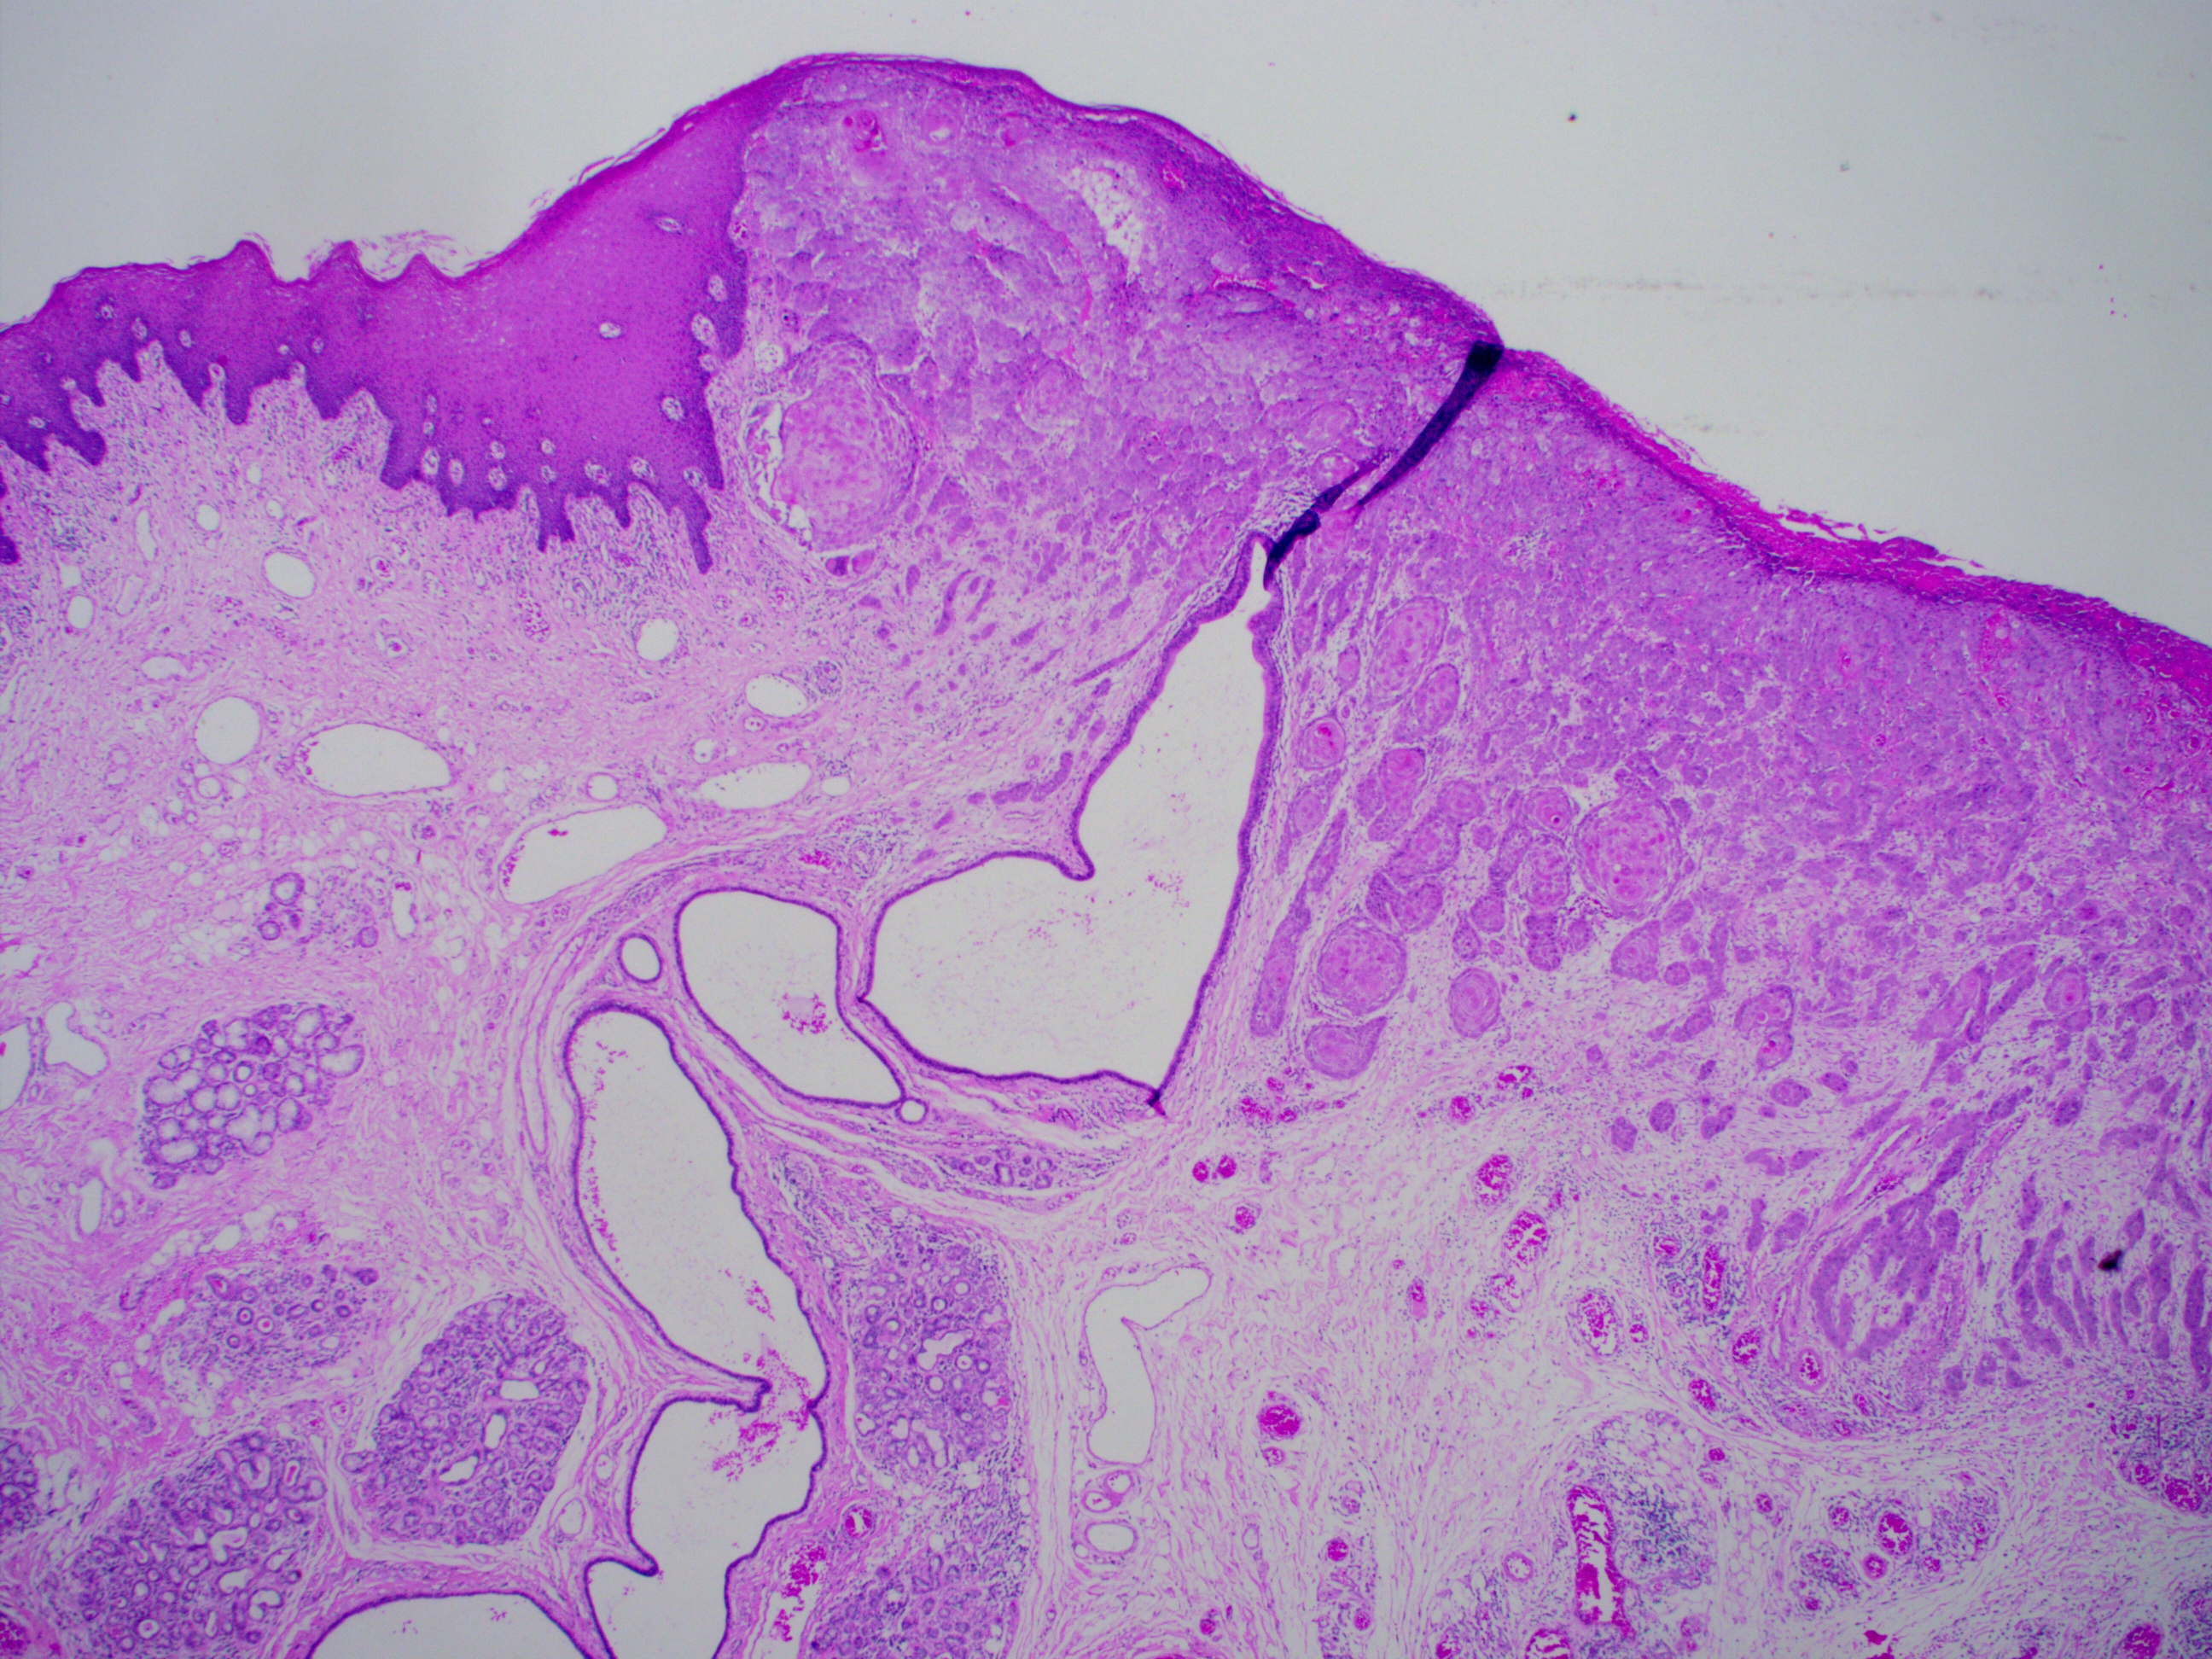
Image 1: H&E stain, original magnification x20.
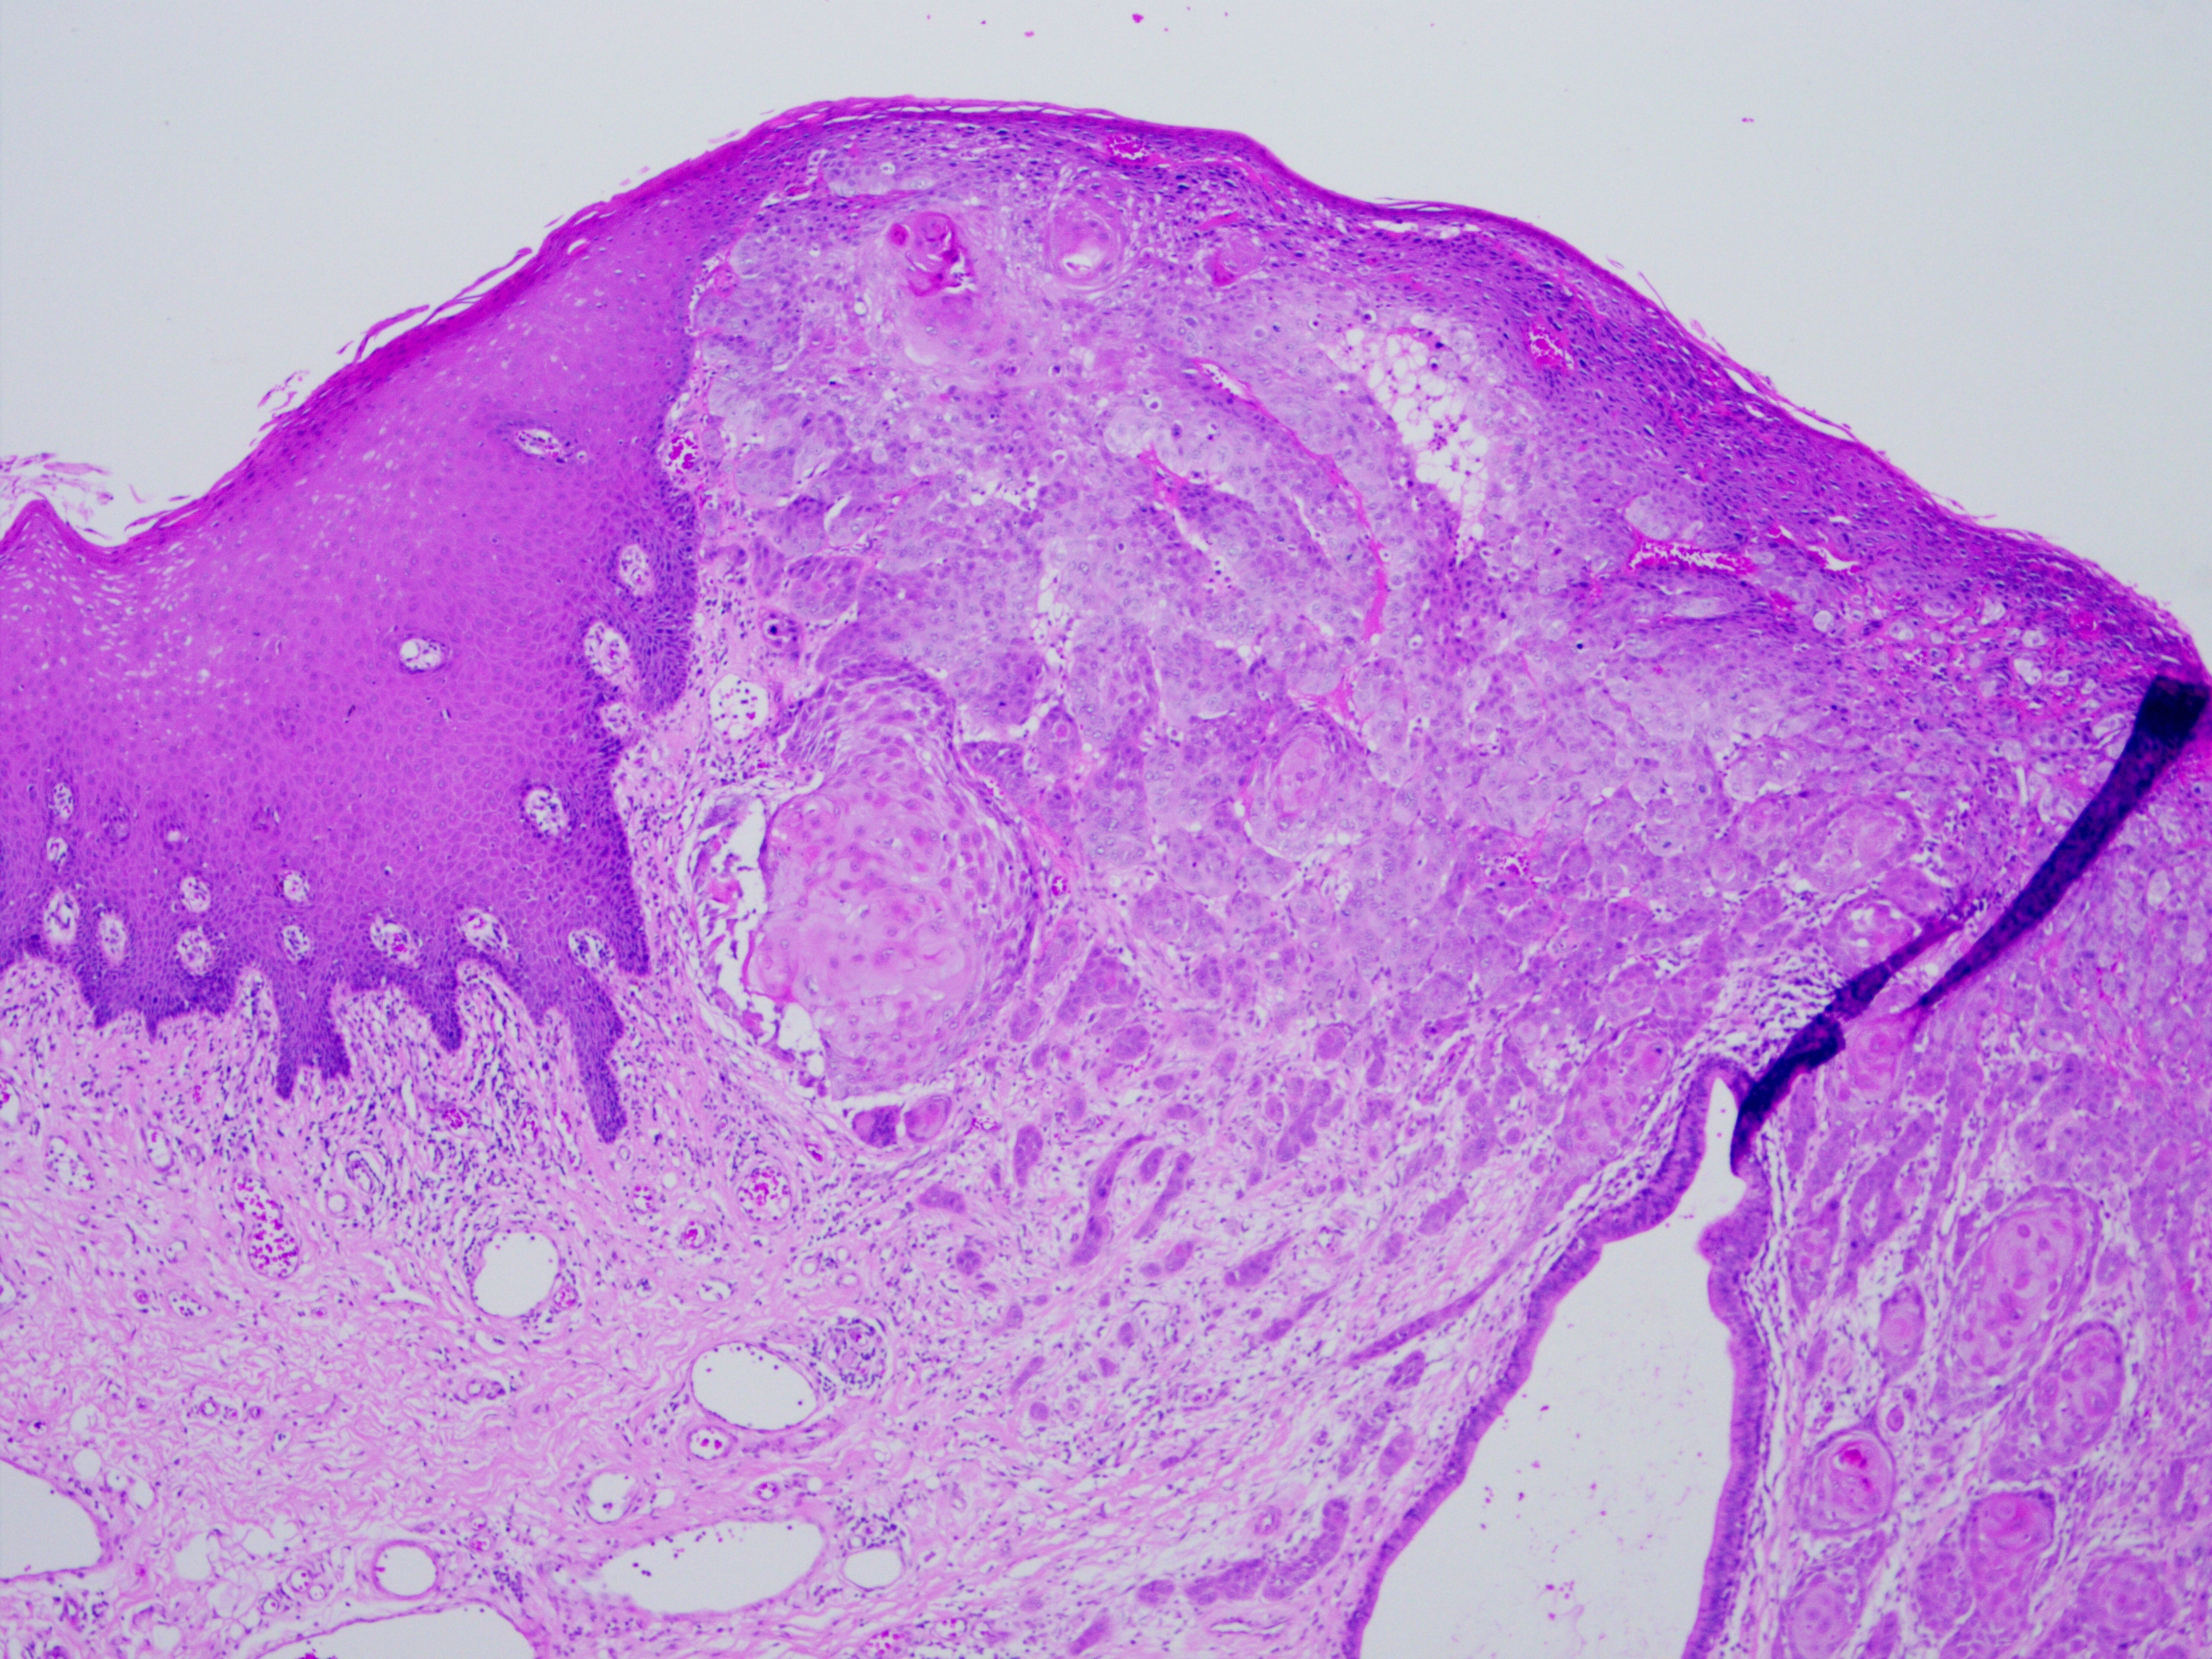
Image 2: H&E stain, original magnification x40.
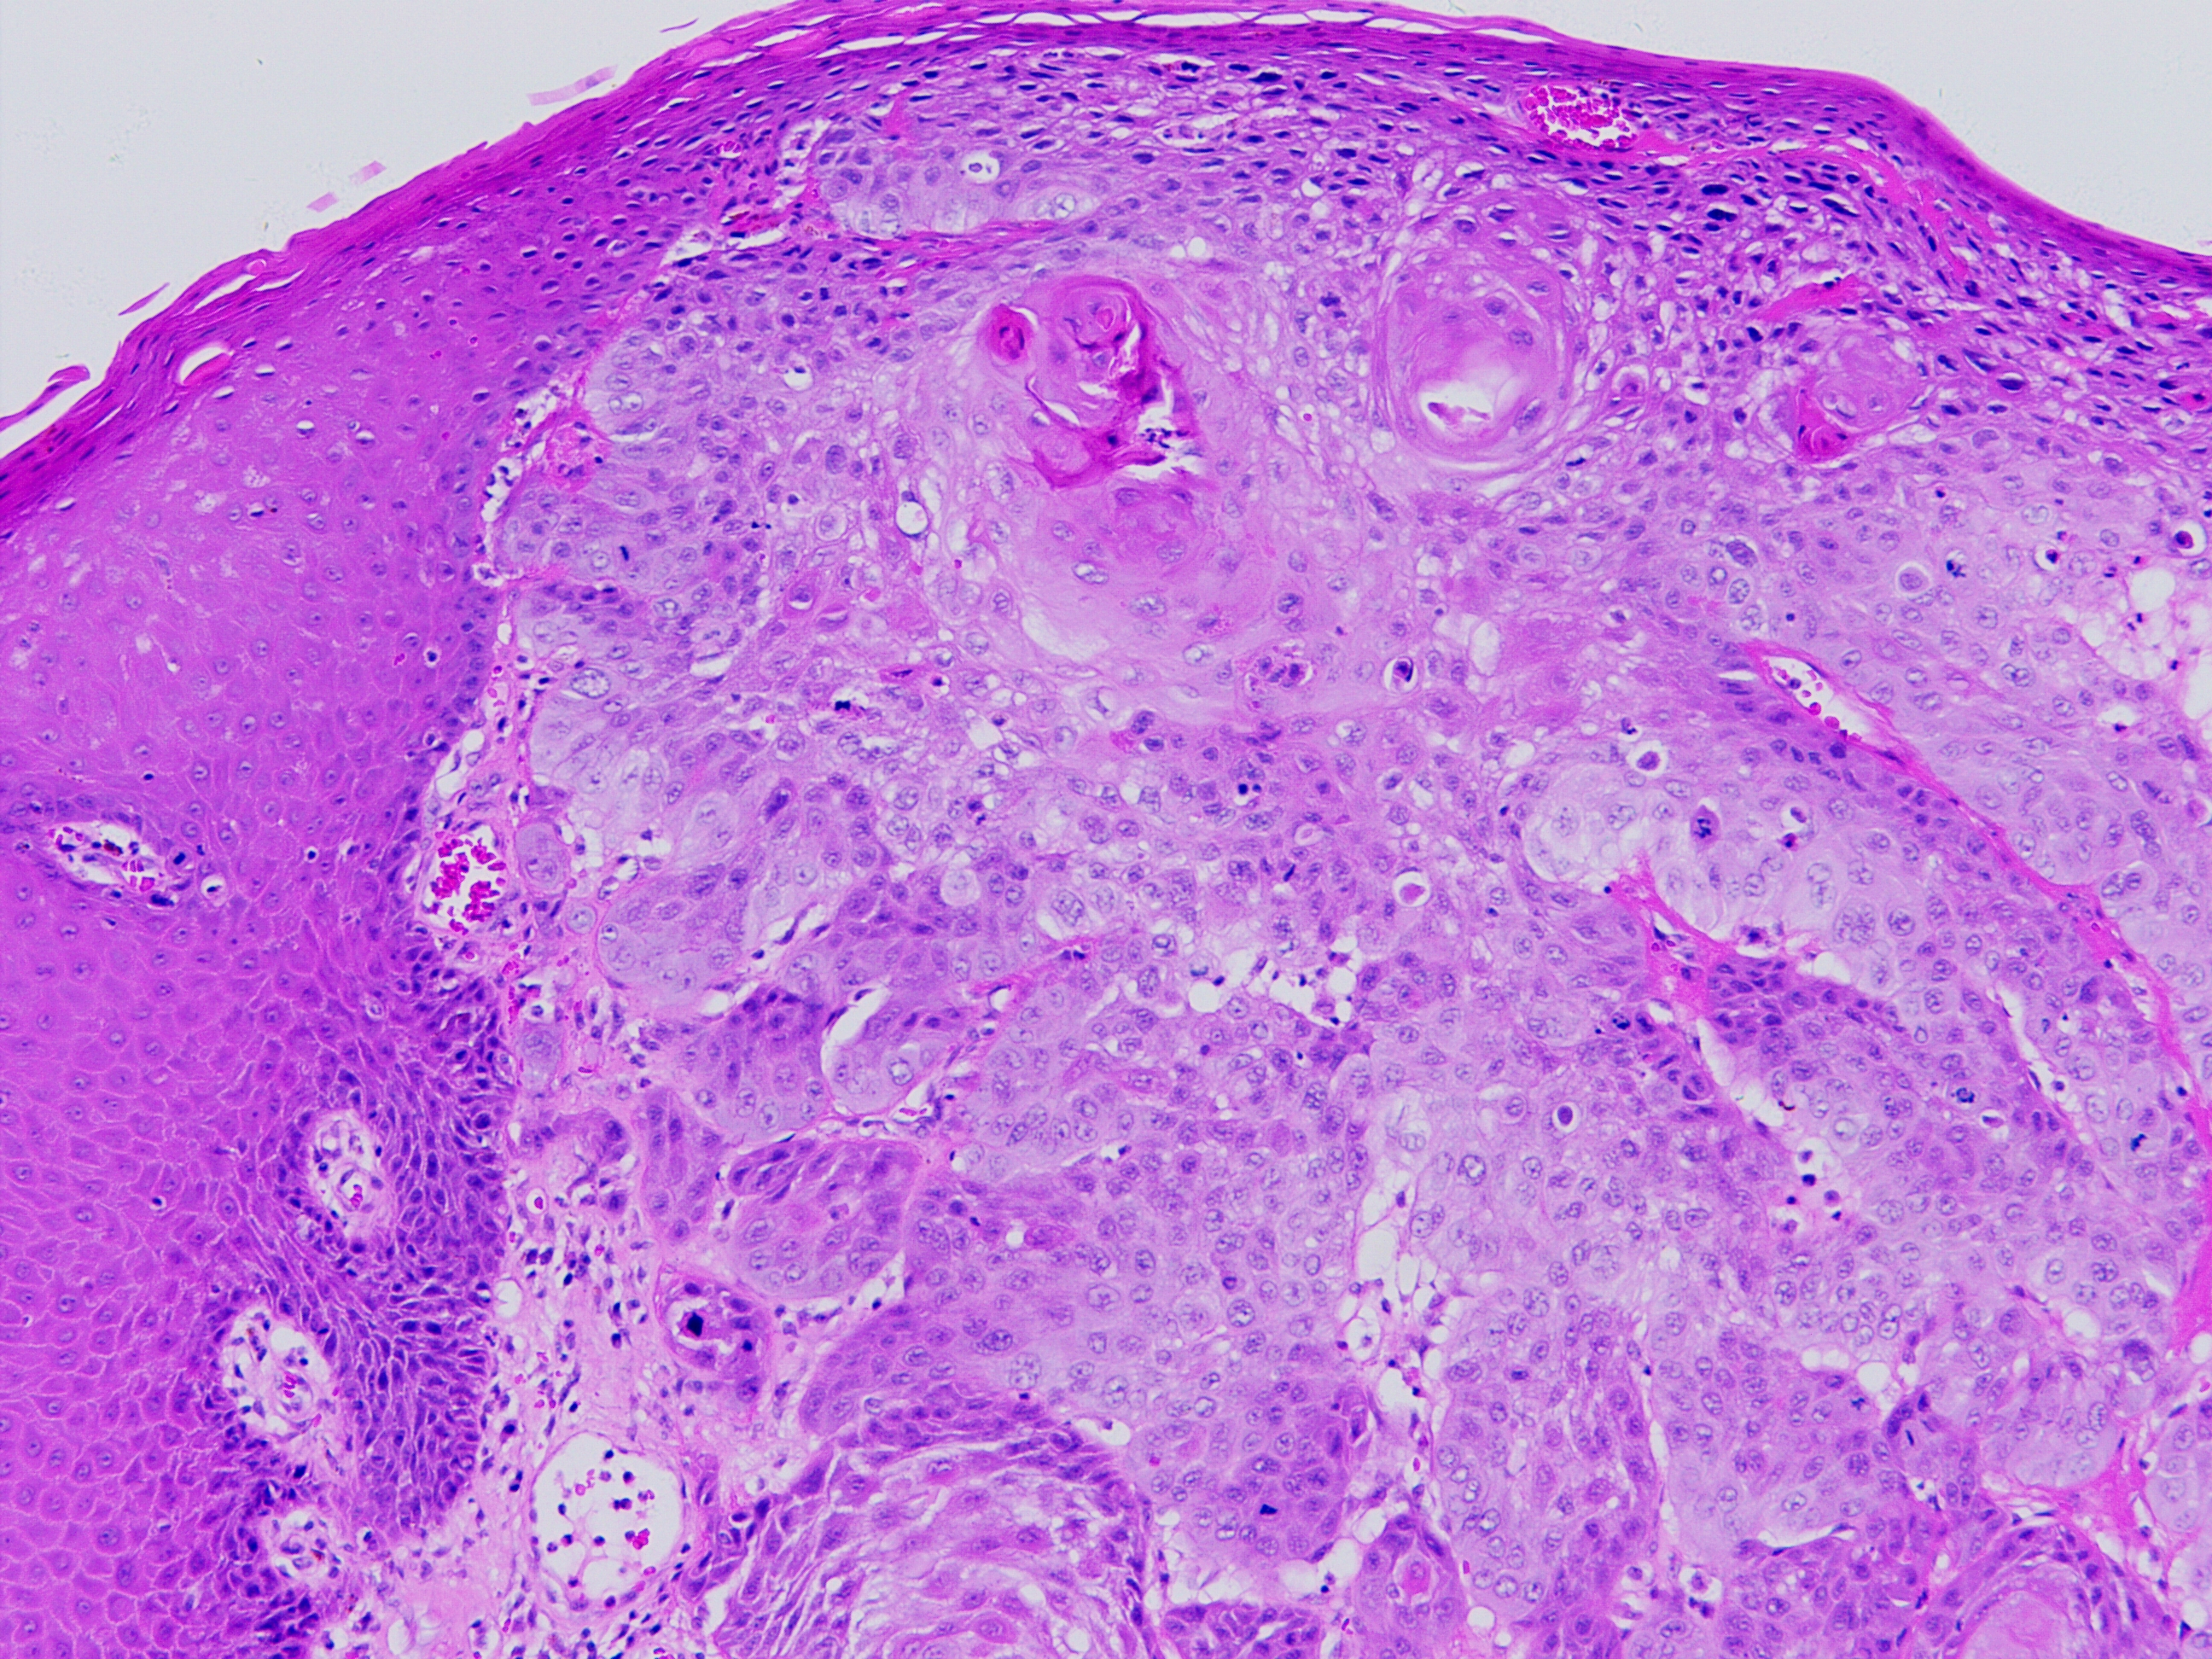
Image 3: H&E stain, original magnification x100.
Three microscope photos: a lesion removed from the tongue, stained with H&E, showing the tumor.
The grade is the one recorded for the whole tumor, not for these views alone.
Diagnosis: oral squamous cell carcinoma
Tumor differentiation: moderately differentiated